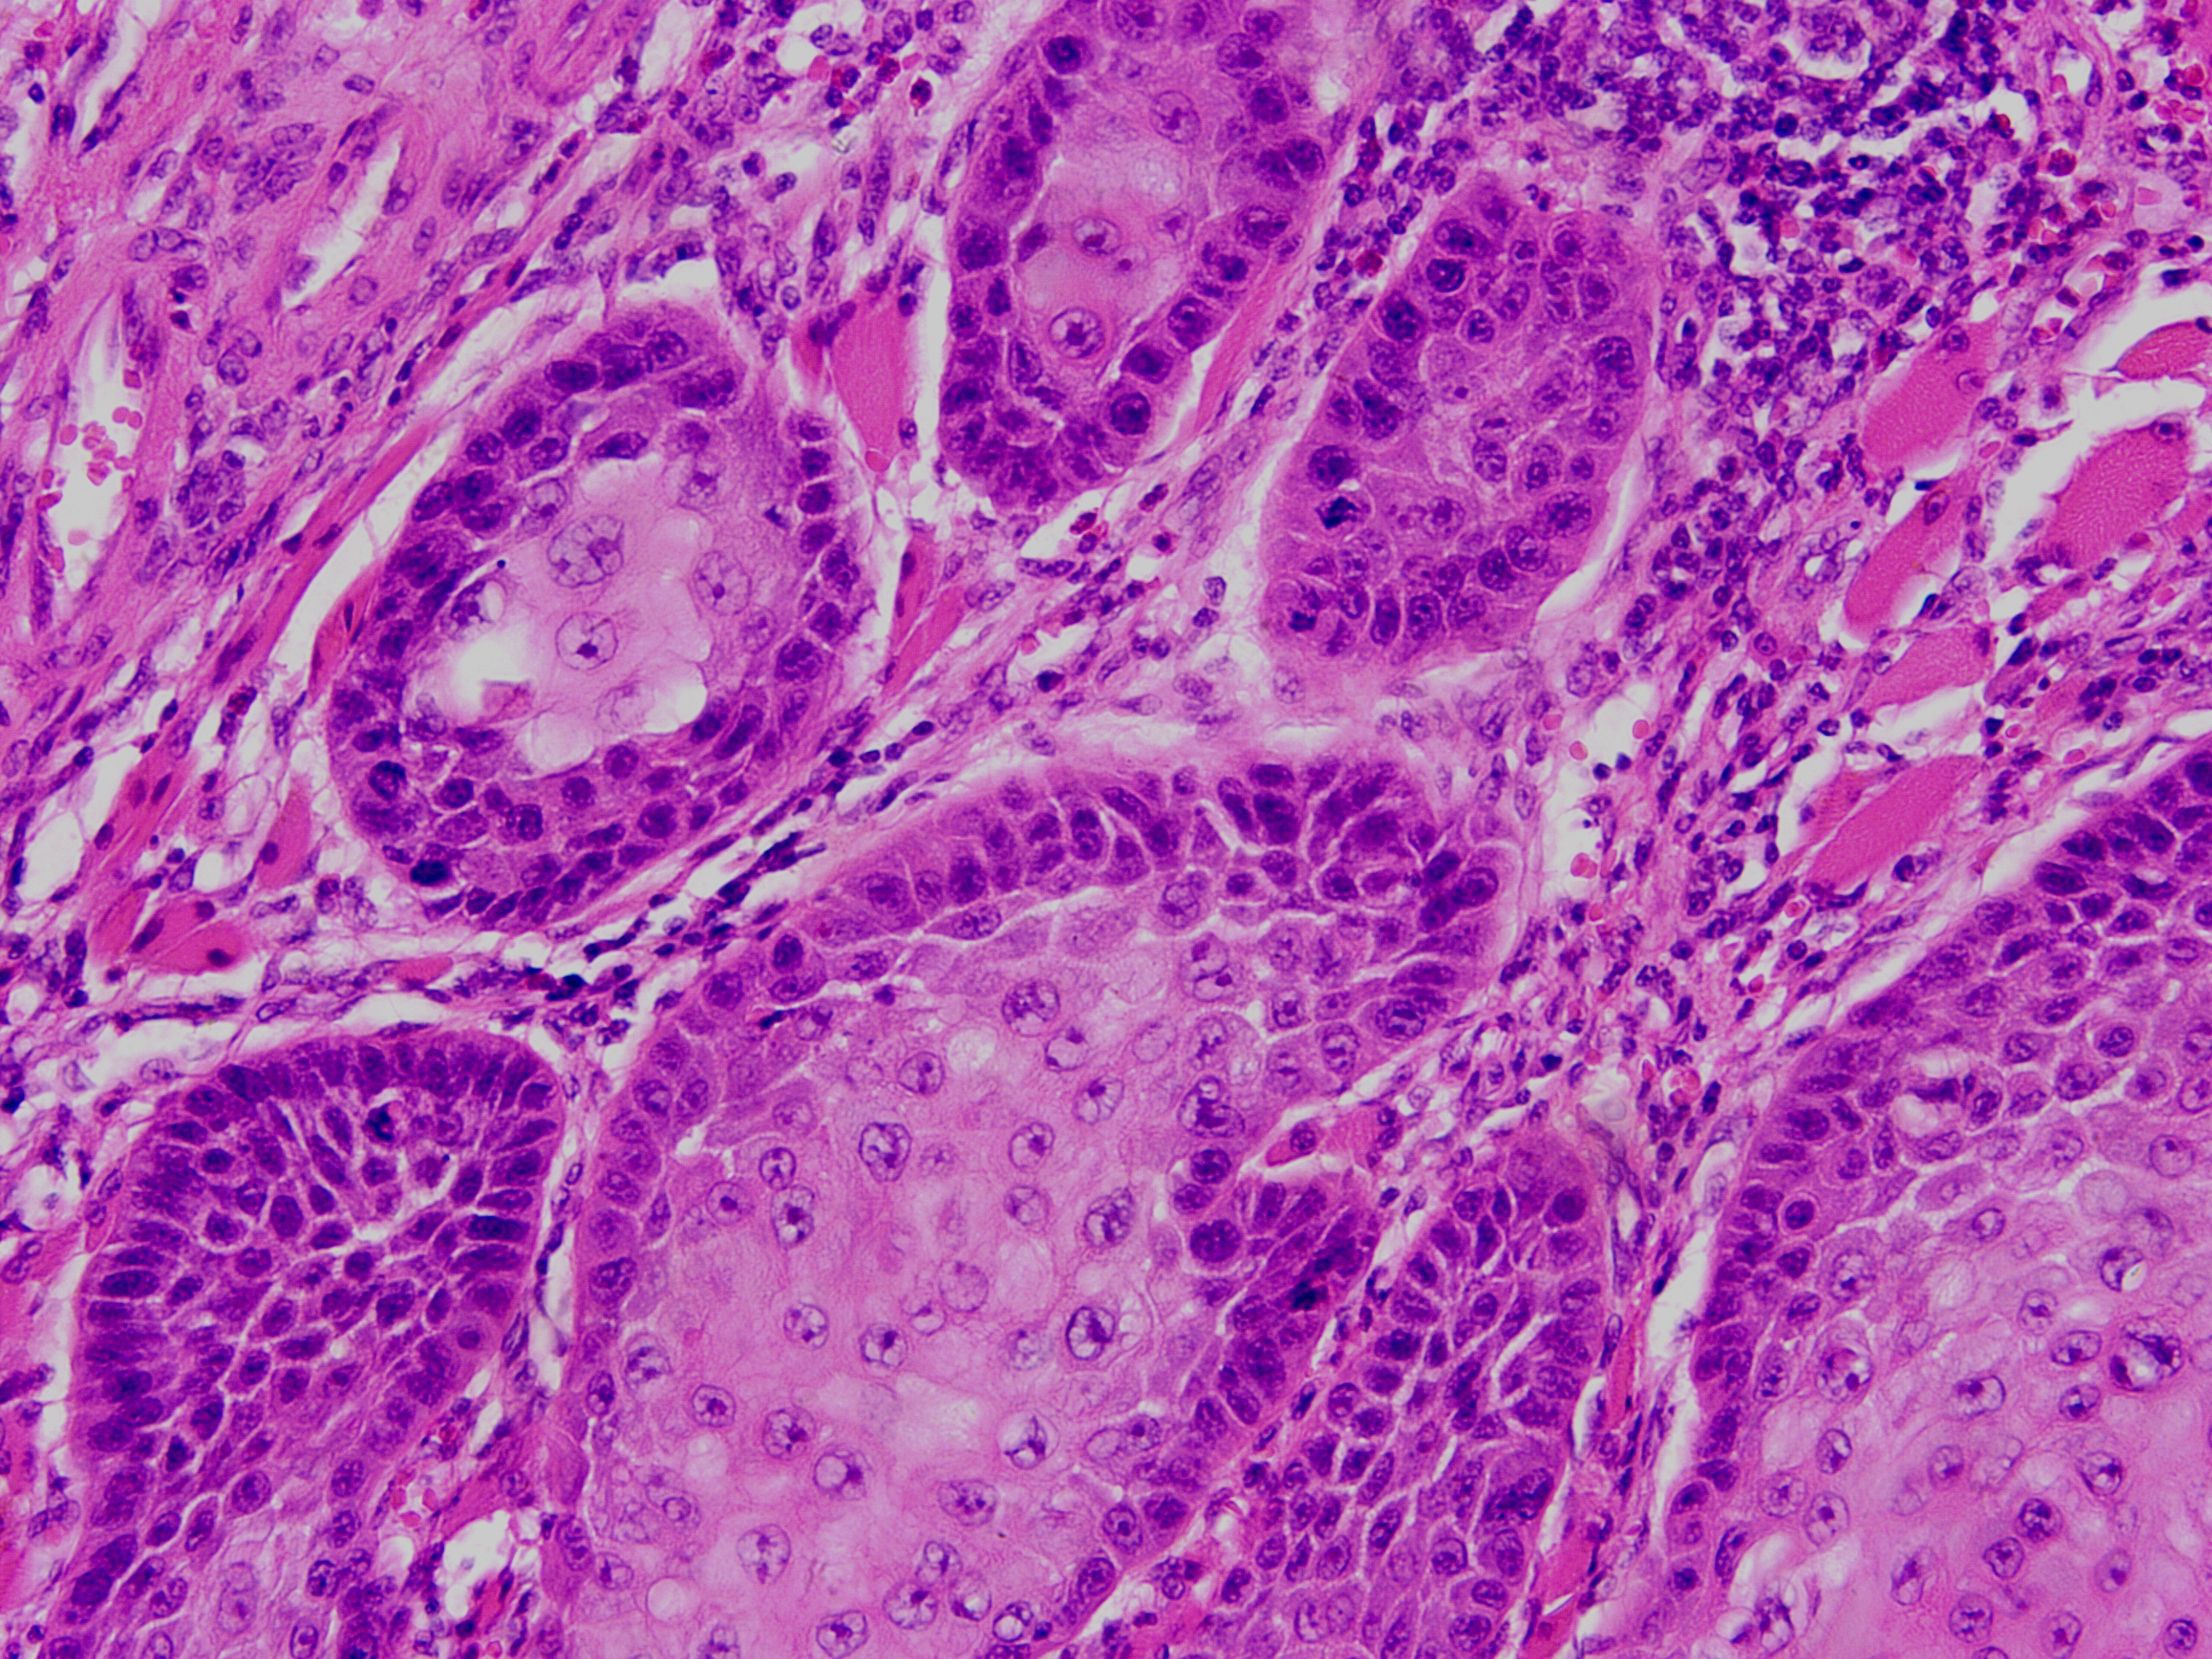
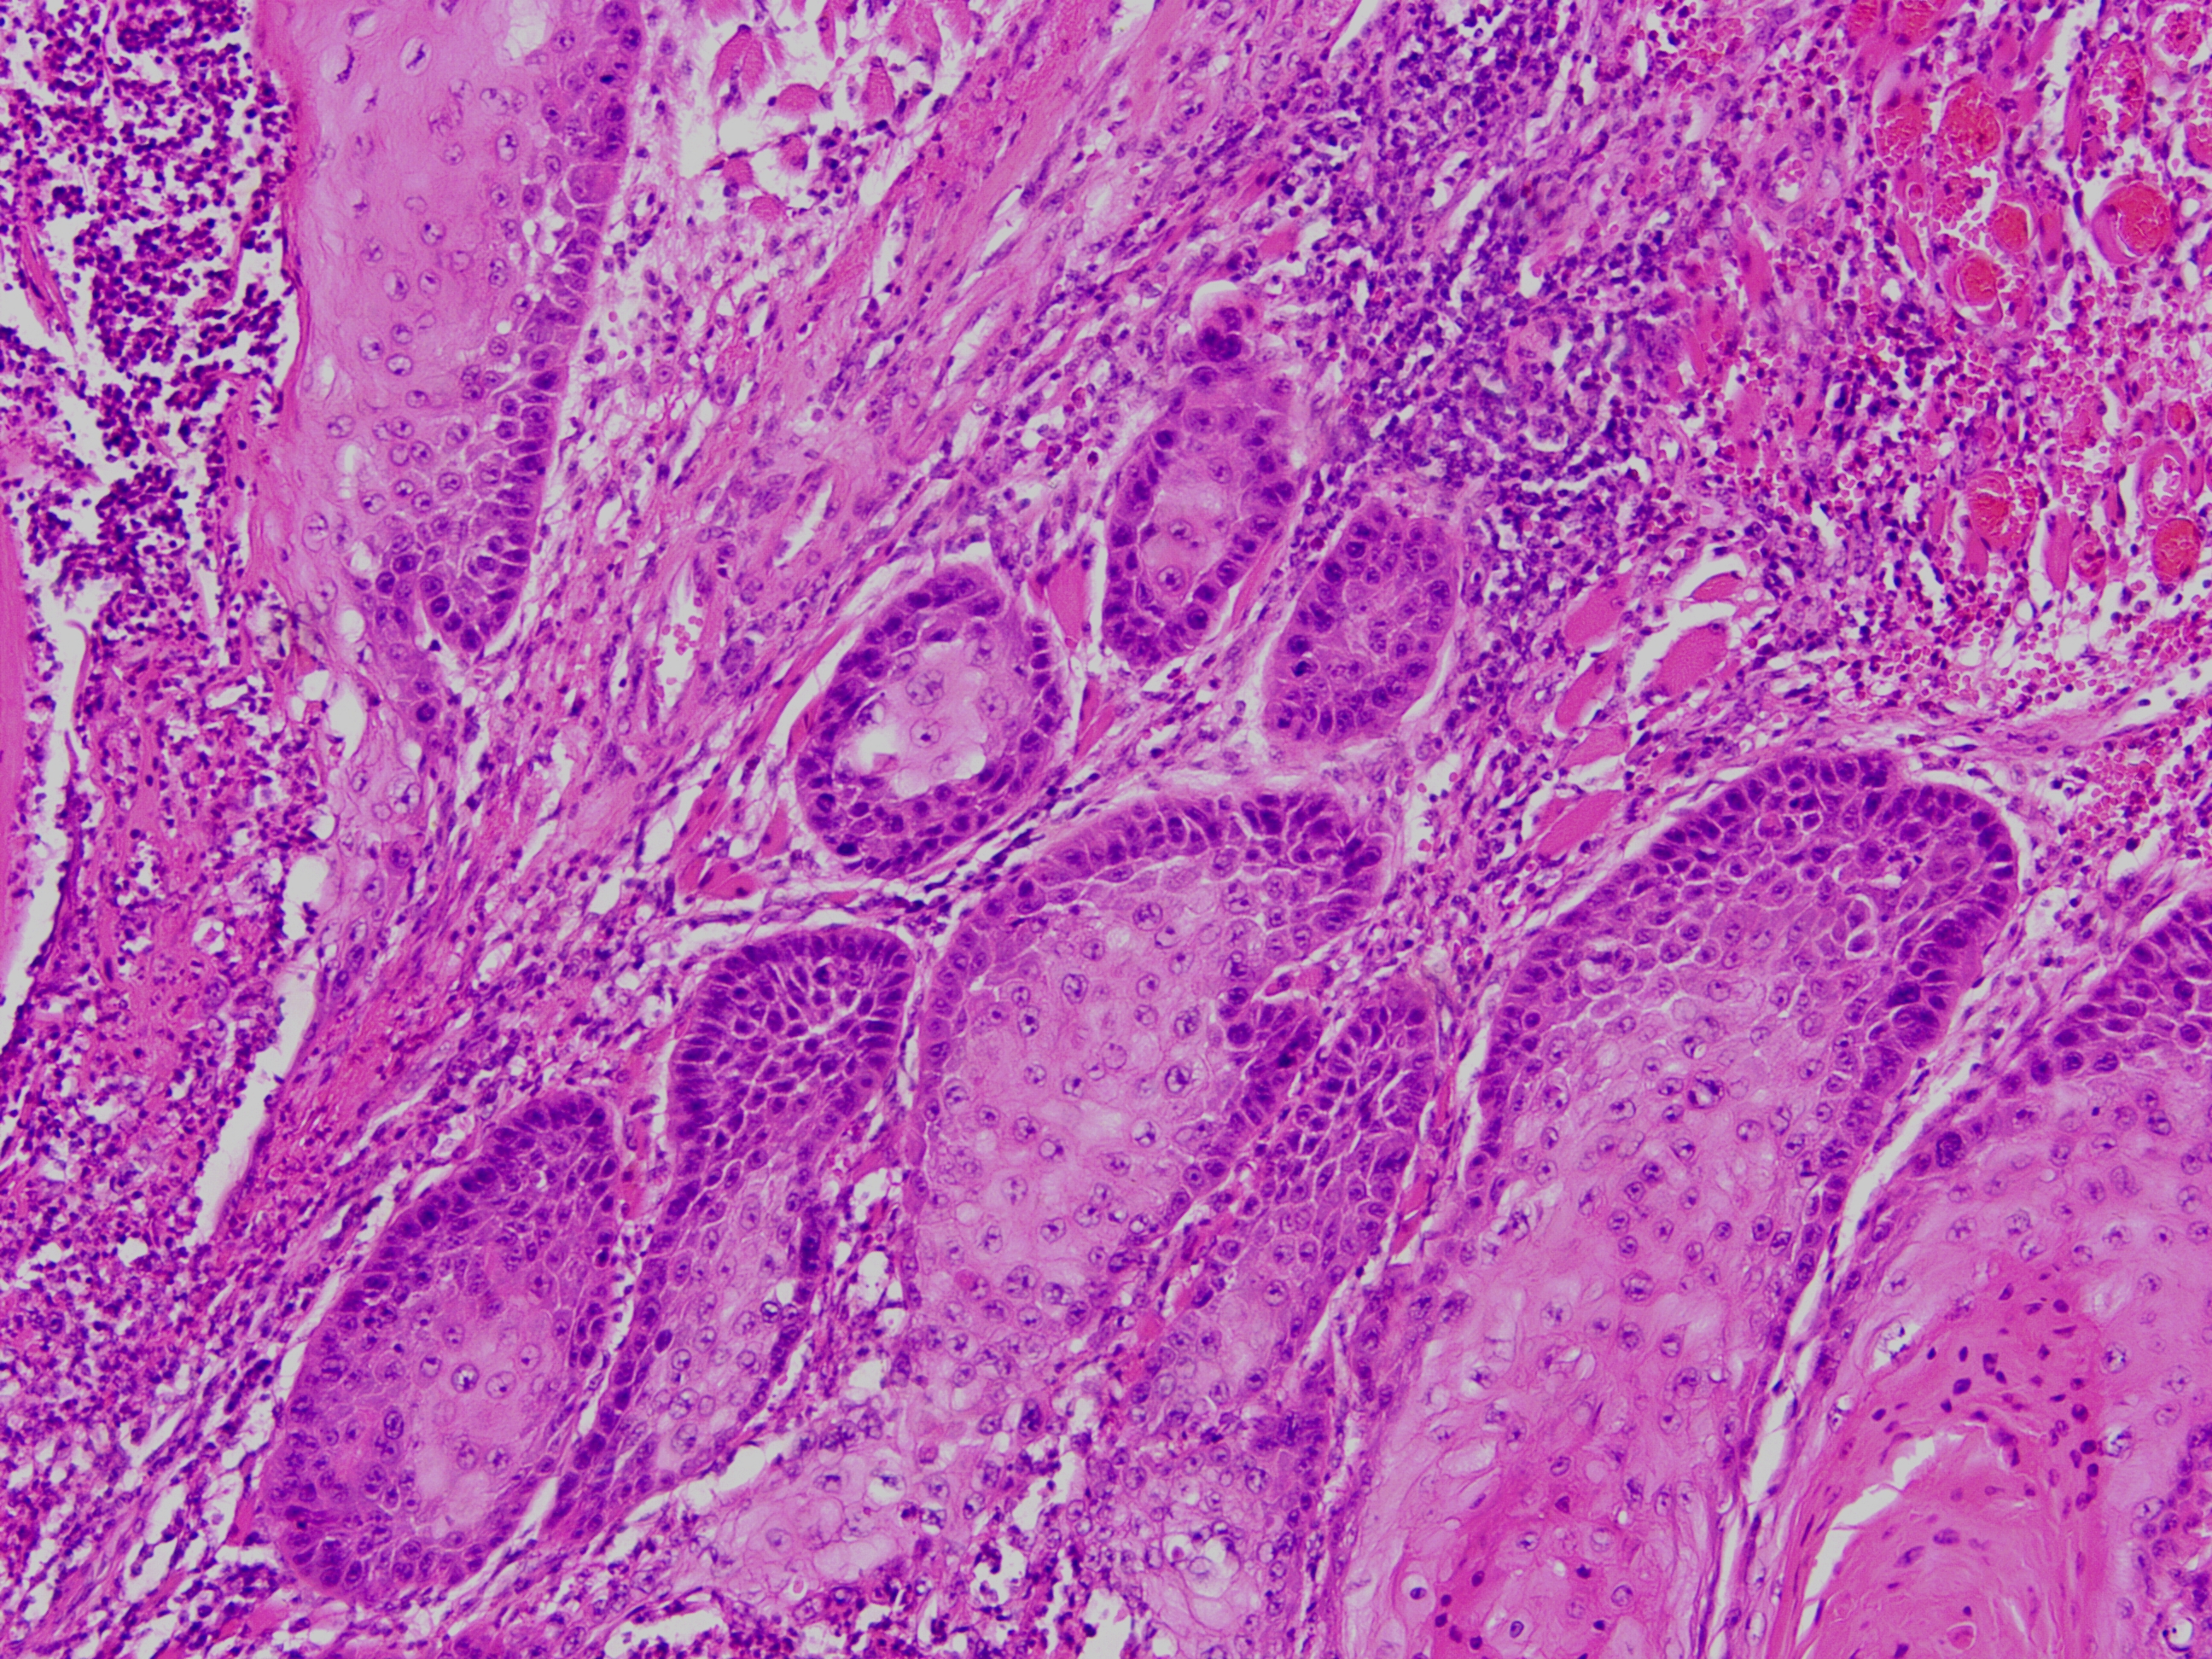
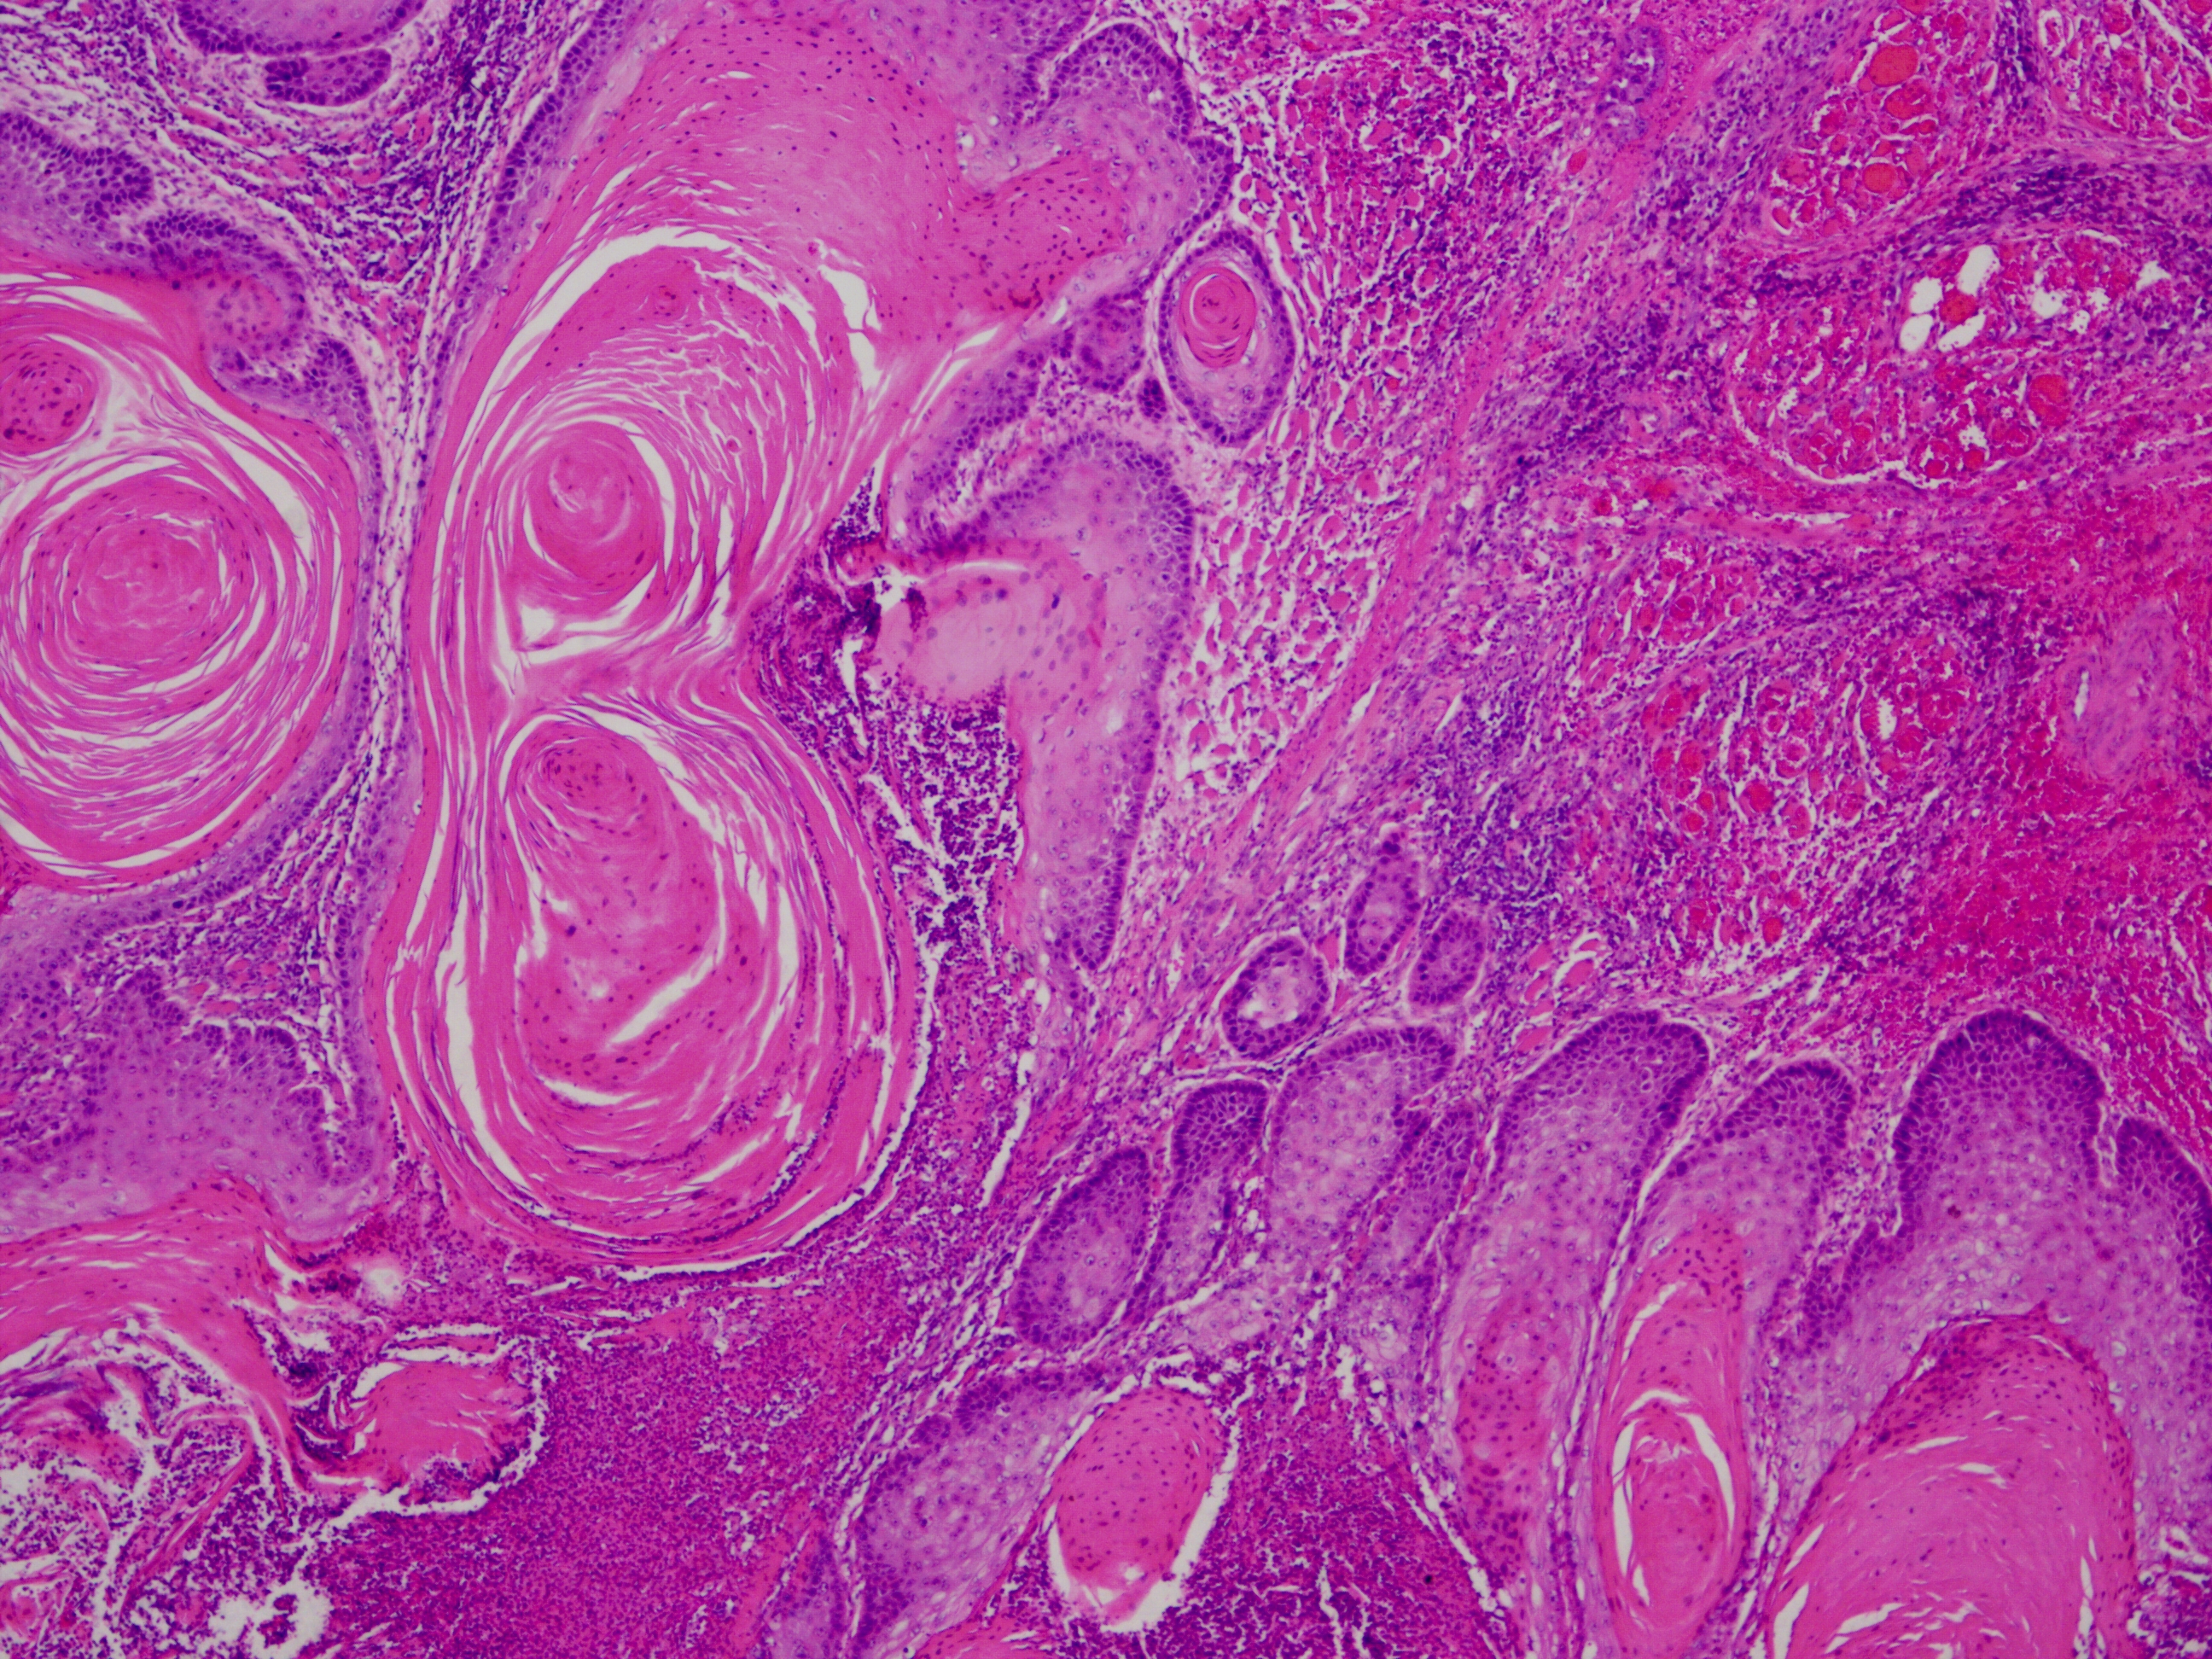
Histology of a lesion of the tongue (H&E). The pathologist photographed the core of the tumor with objectives of 20×, 10× and 4×, in that order.
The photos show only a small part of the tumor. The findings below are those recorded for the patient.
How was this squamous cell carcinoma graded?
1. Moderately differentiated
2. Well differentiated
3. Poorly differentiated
Well differentiated (option 2).
There is no record of perineural invasion, vascular invasion or regional lymph node metastasis. The surgical margin was clear of tumor.